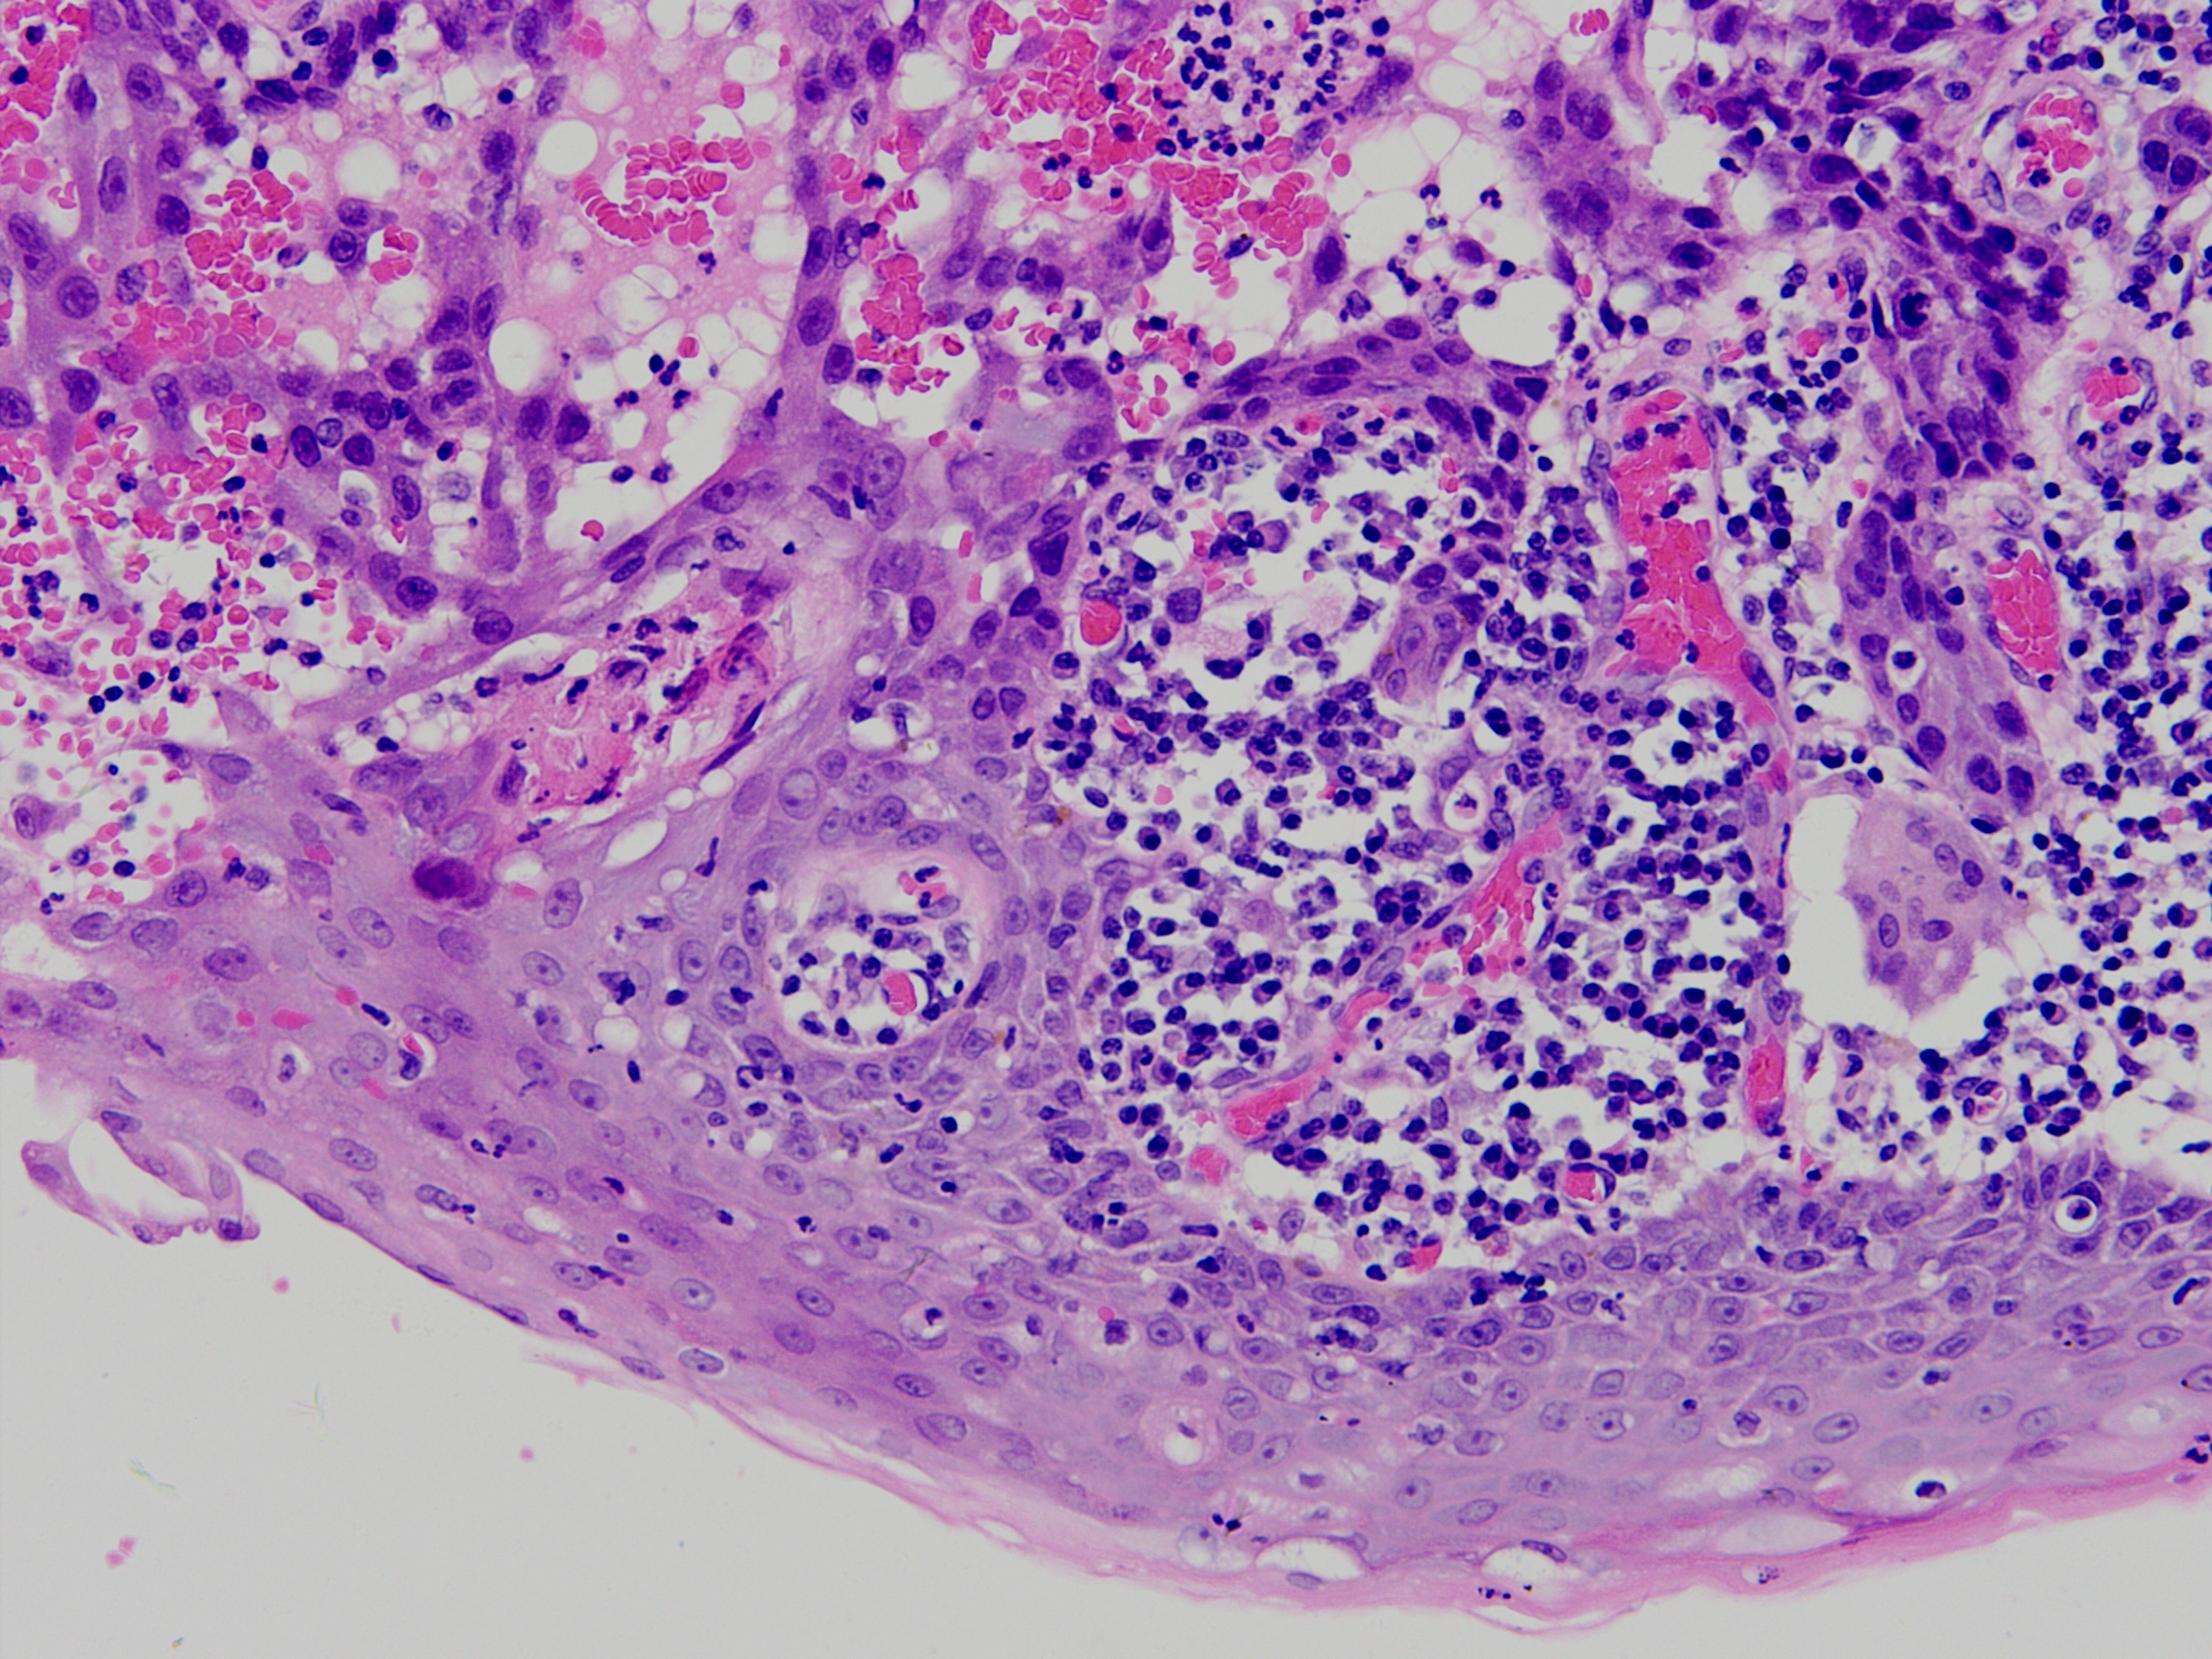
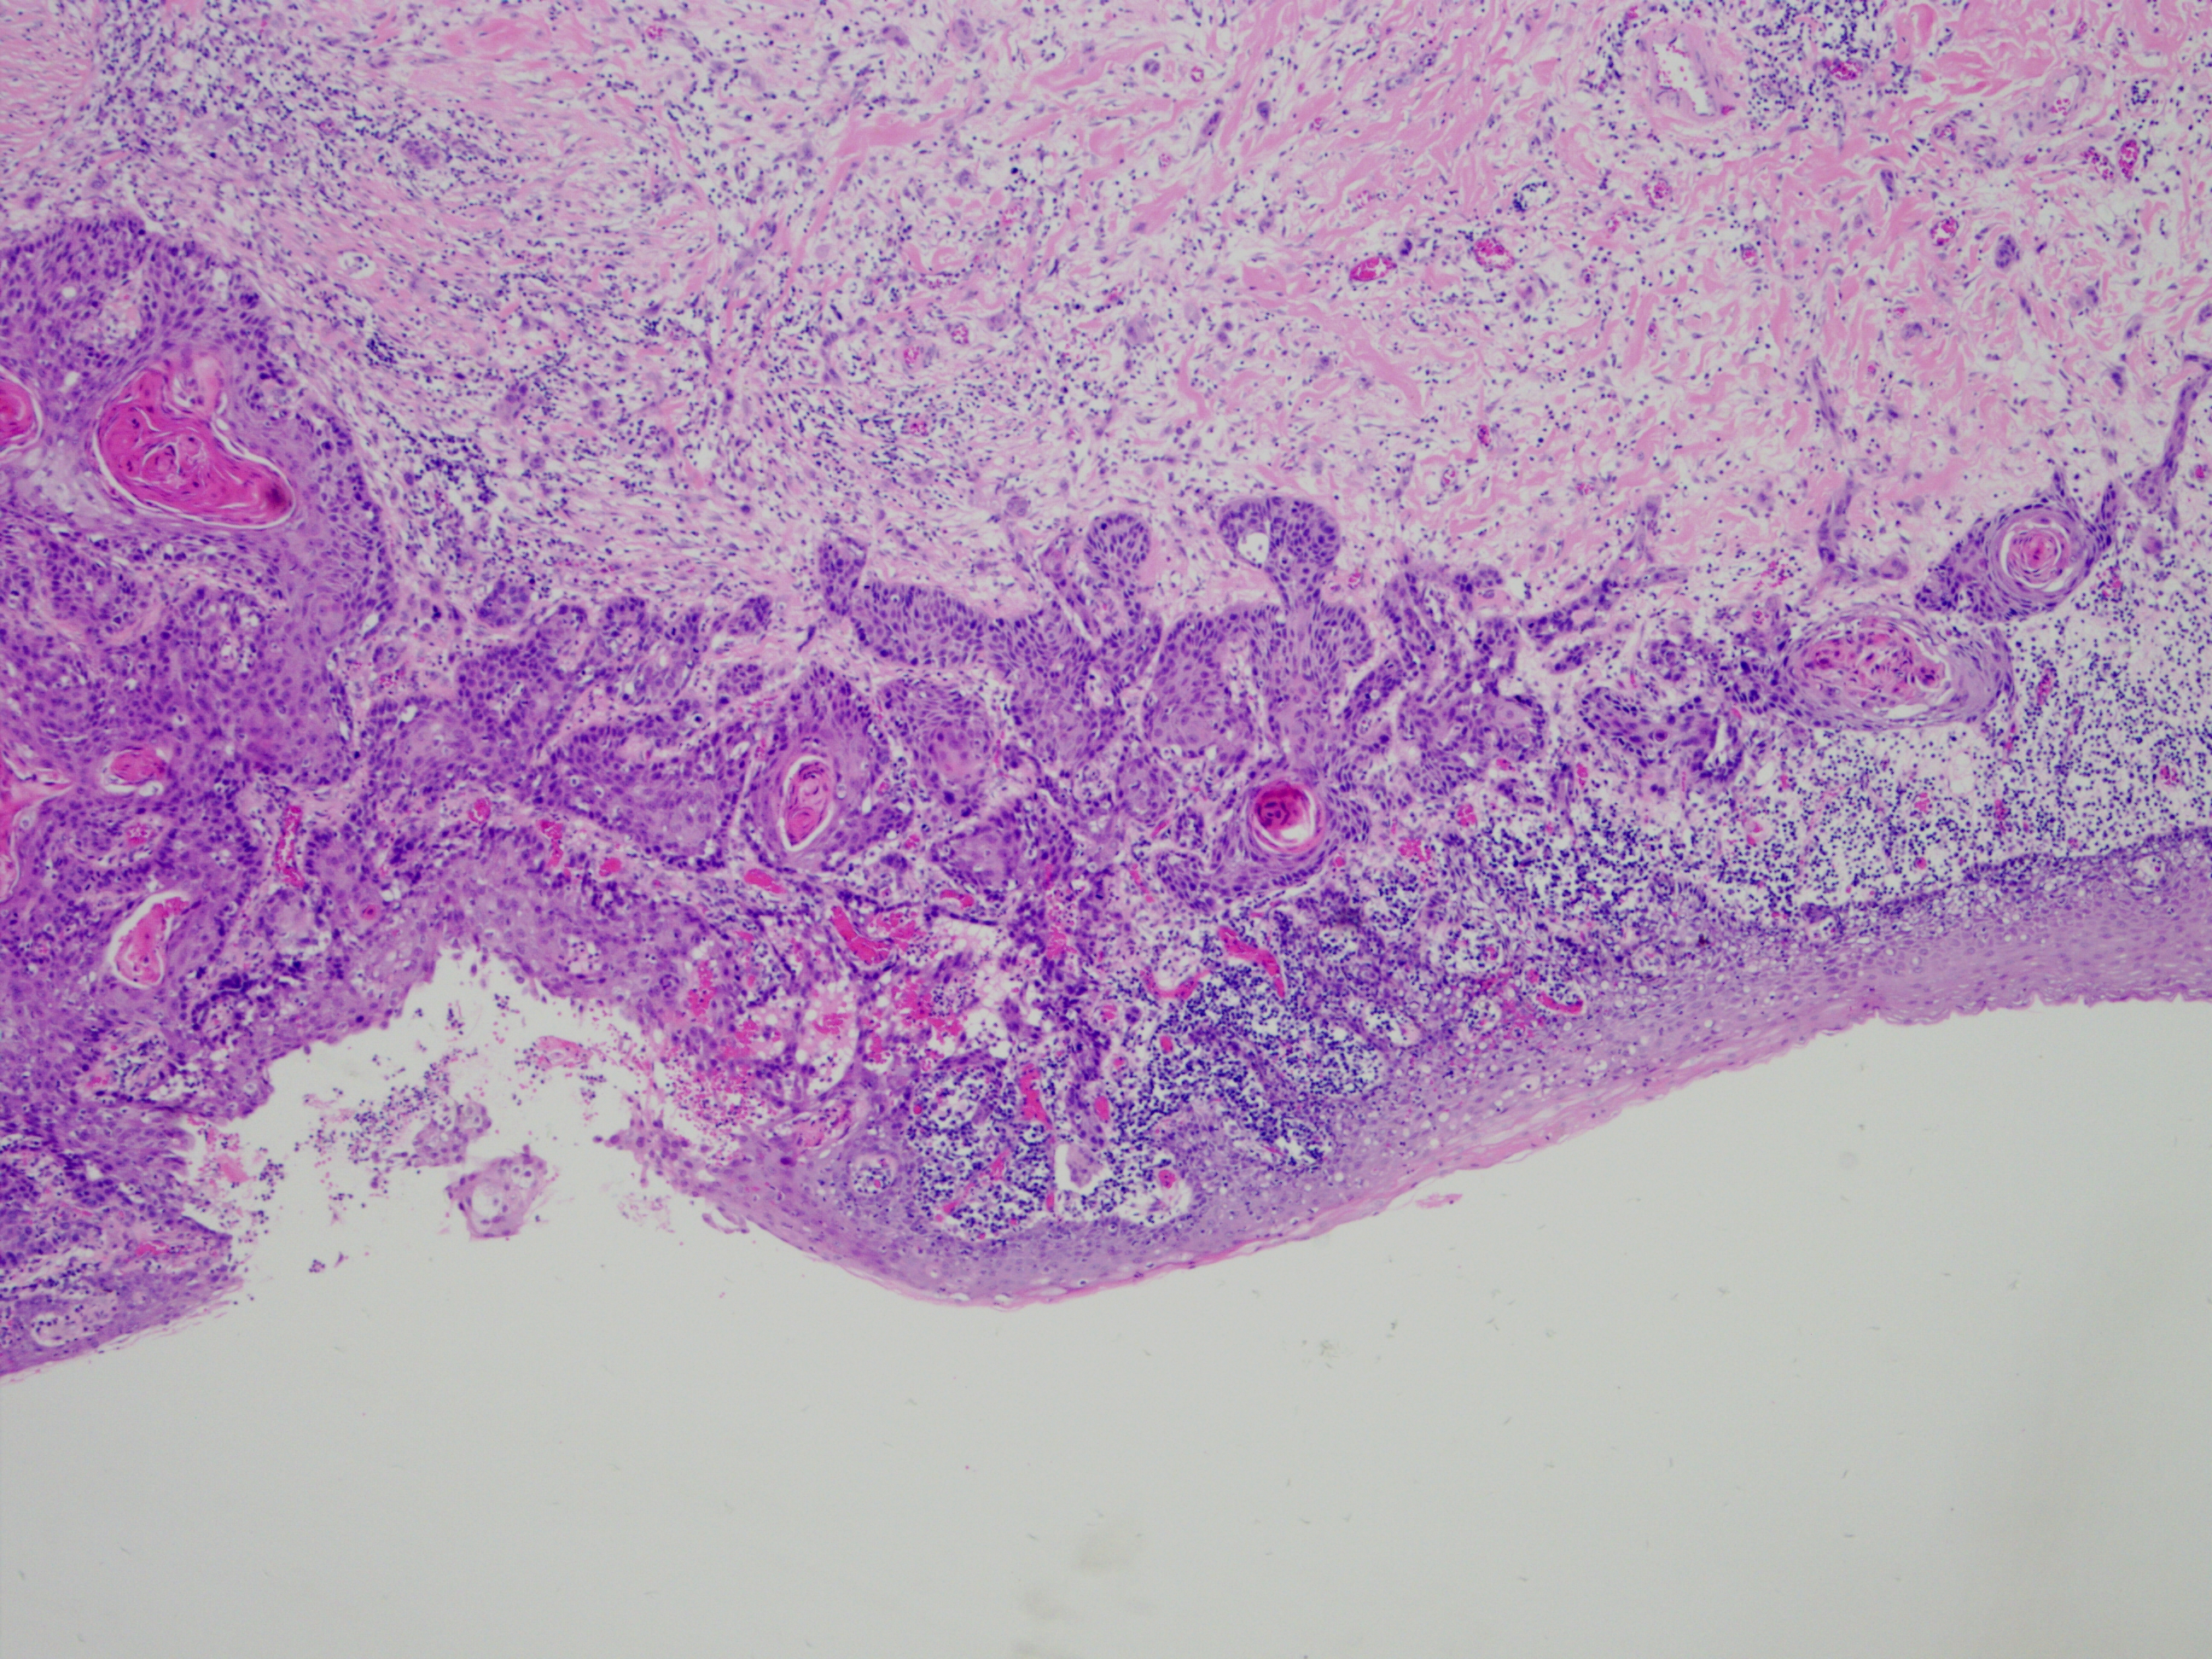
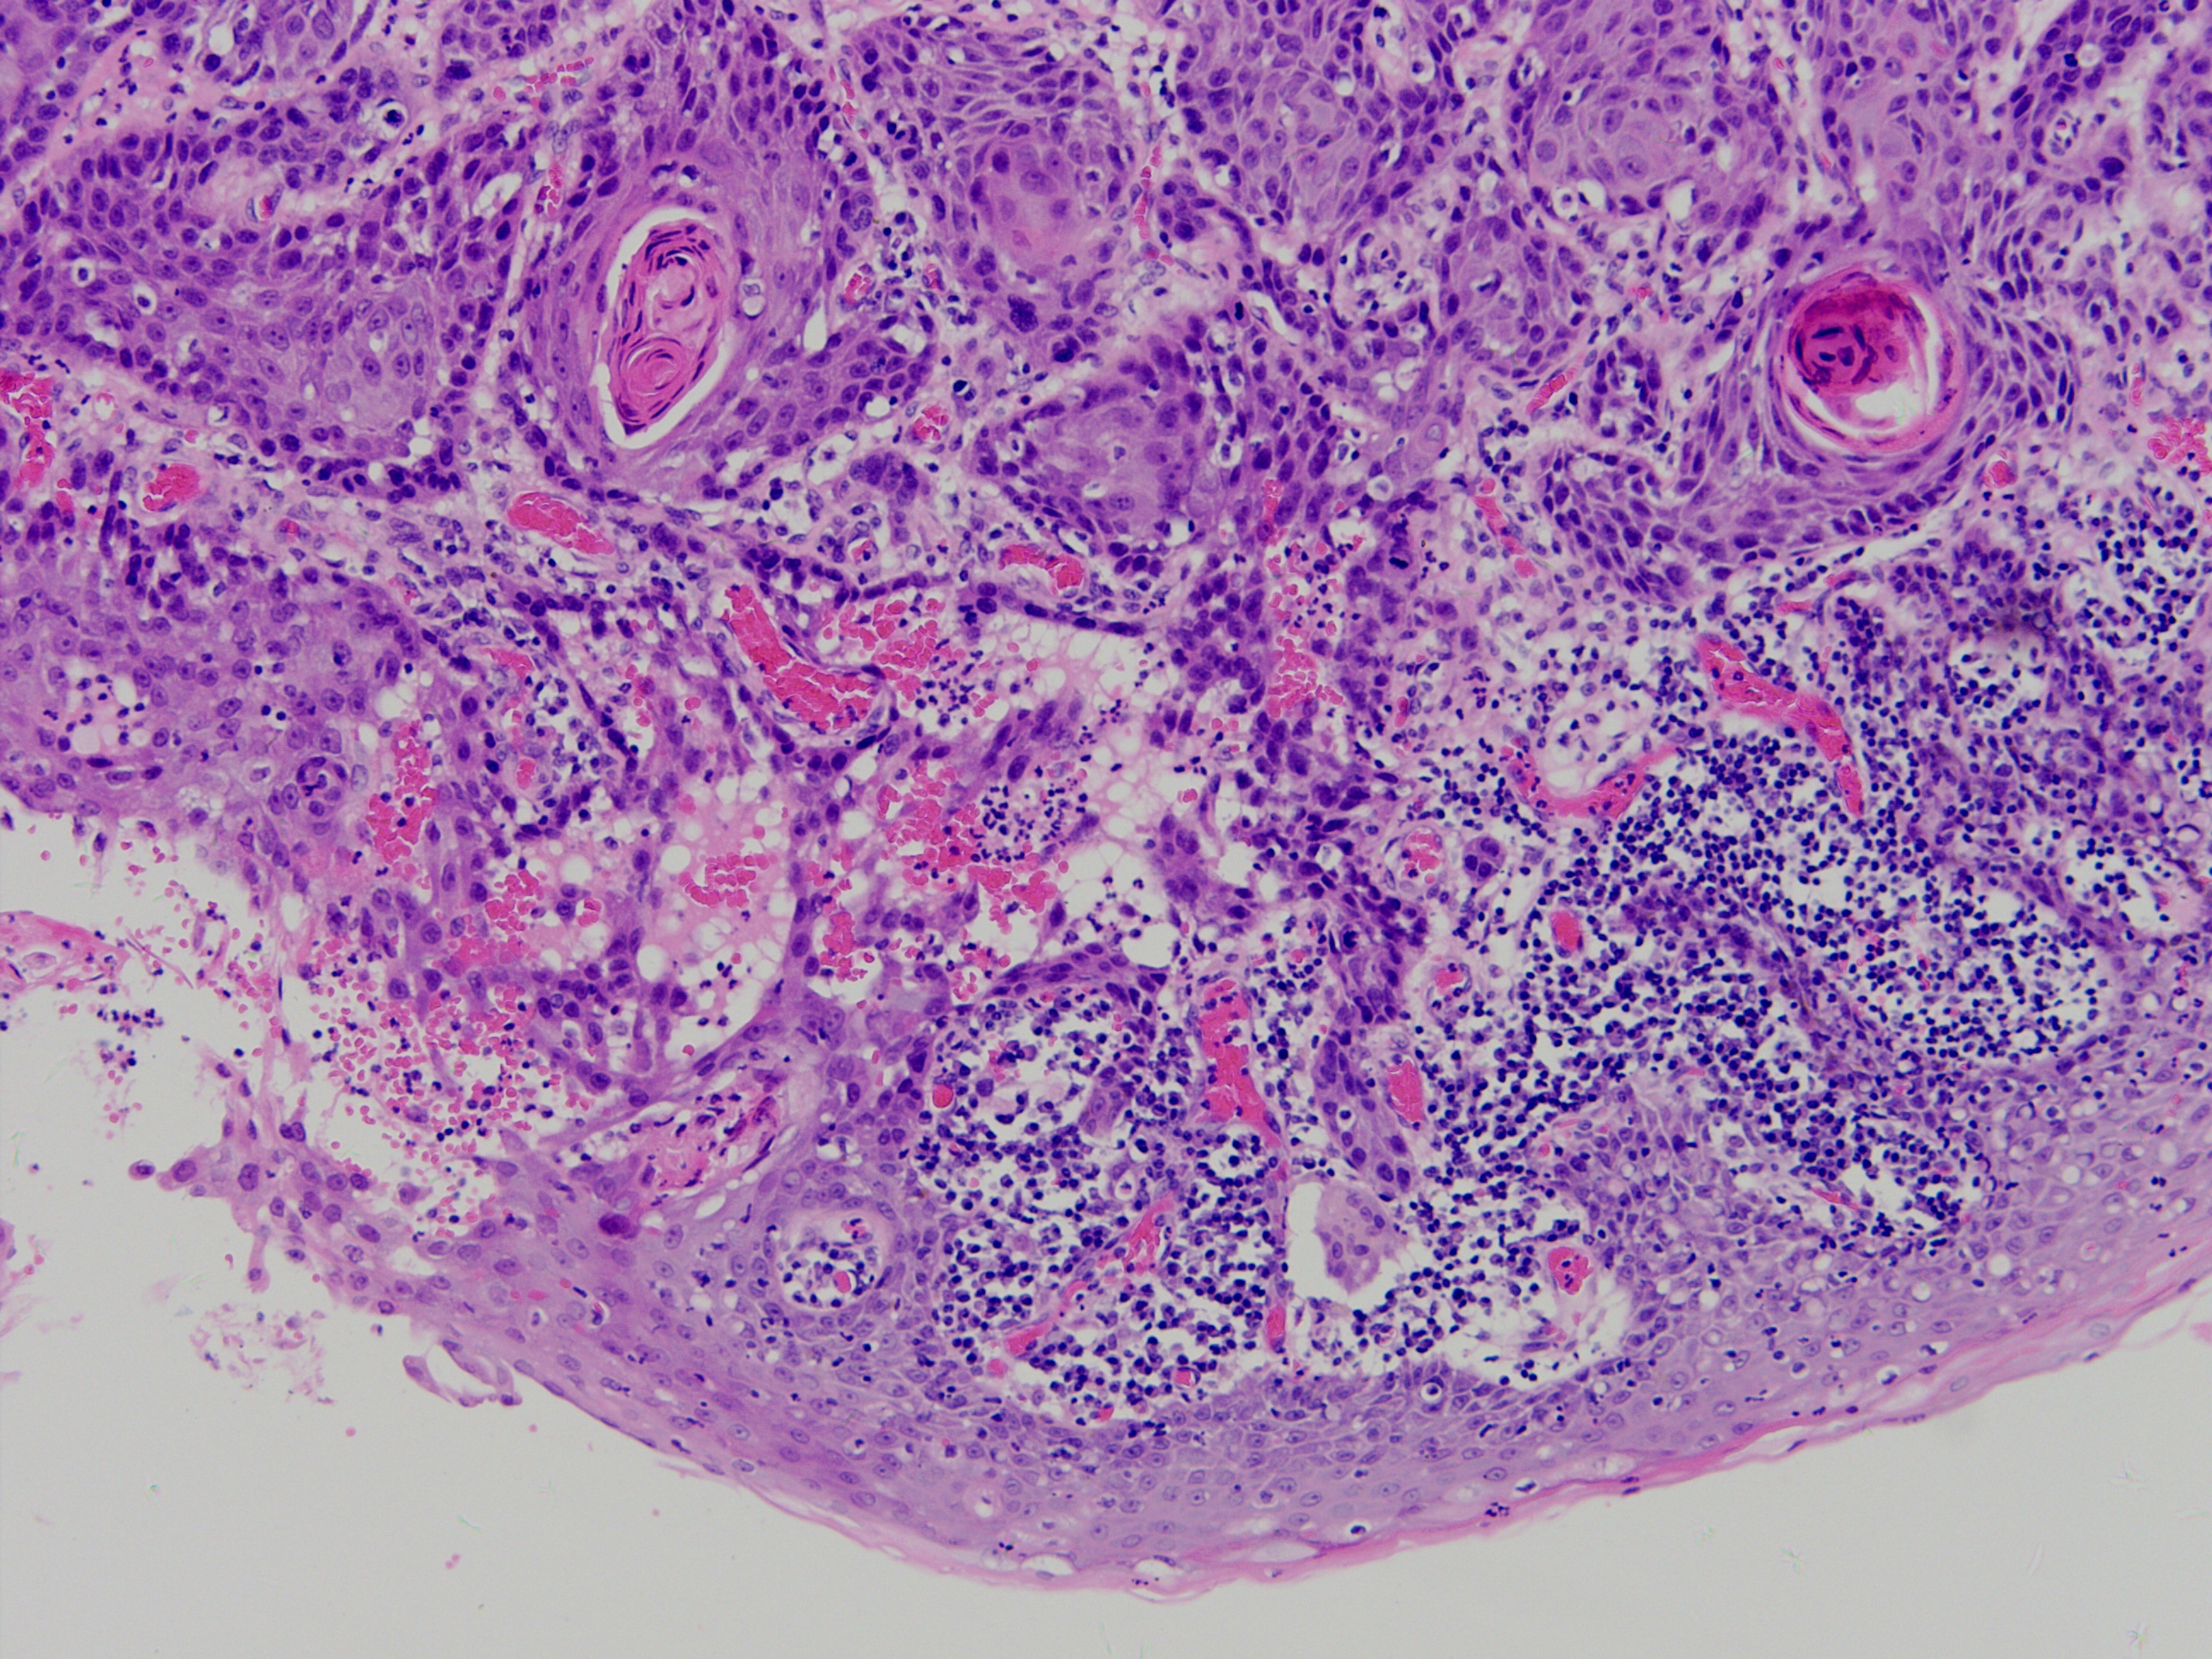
H&E-stained tissue from a patient who had surgery for a lesion of the inner cheek. The photos show the tumor at original magnifications of x200, x40 and x100, in that order.
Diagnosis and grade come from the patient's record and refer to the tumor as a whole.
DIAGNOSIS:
Squamous cell carcinoma (SCC), moderately differentiated.